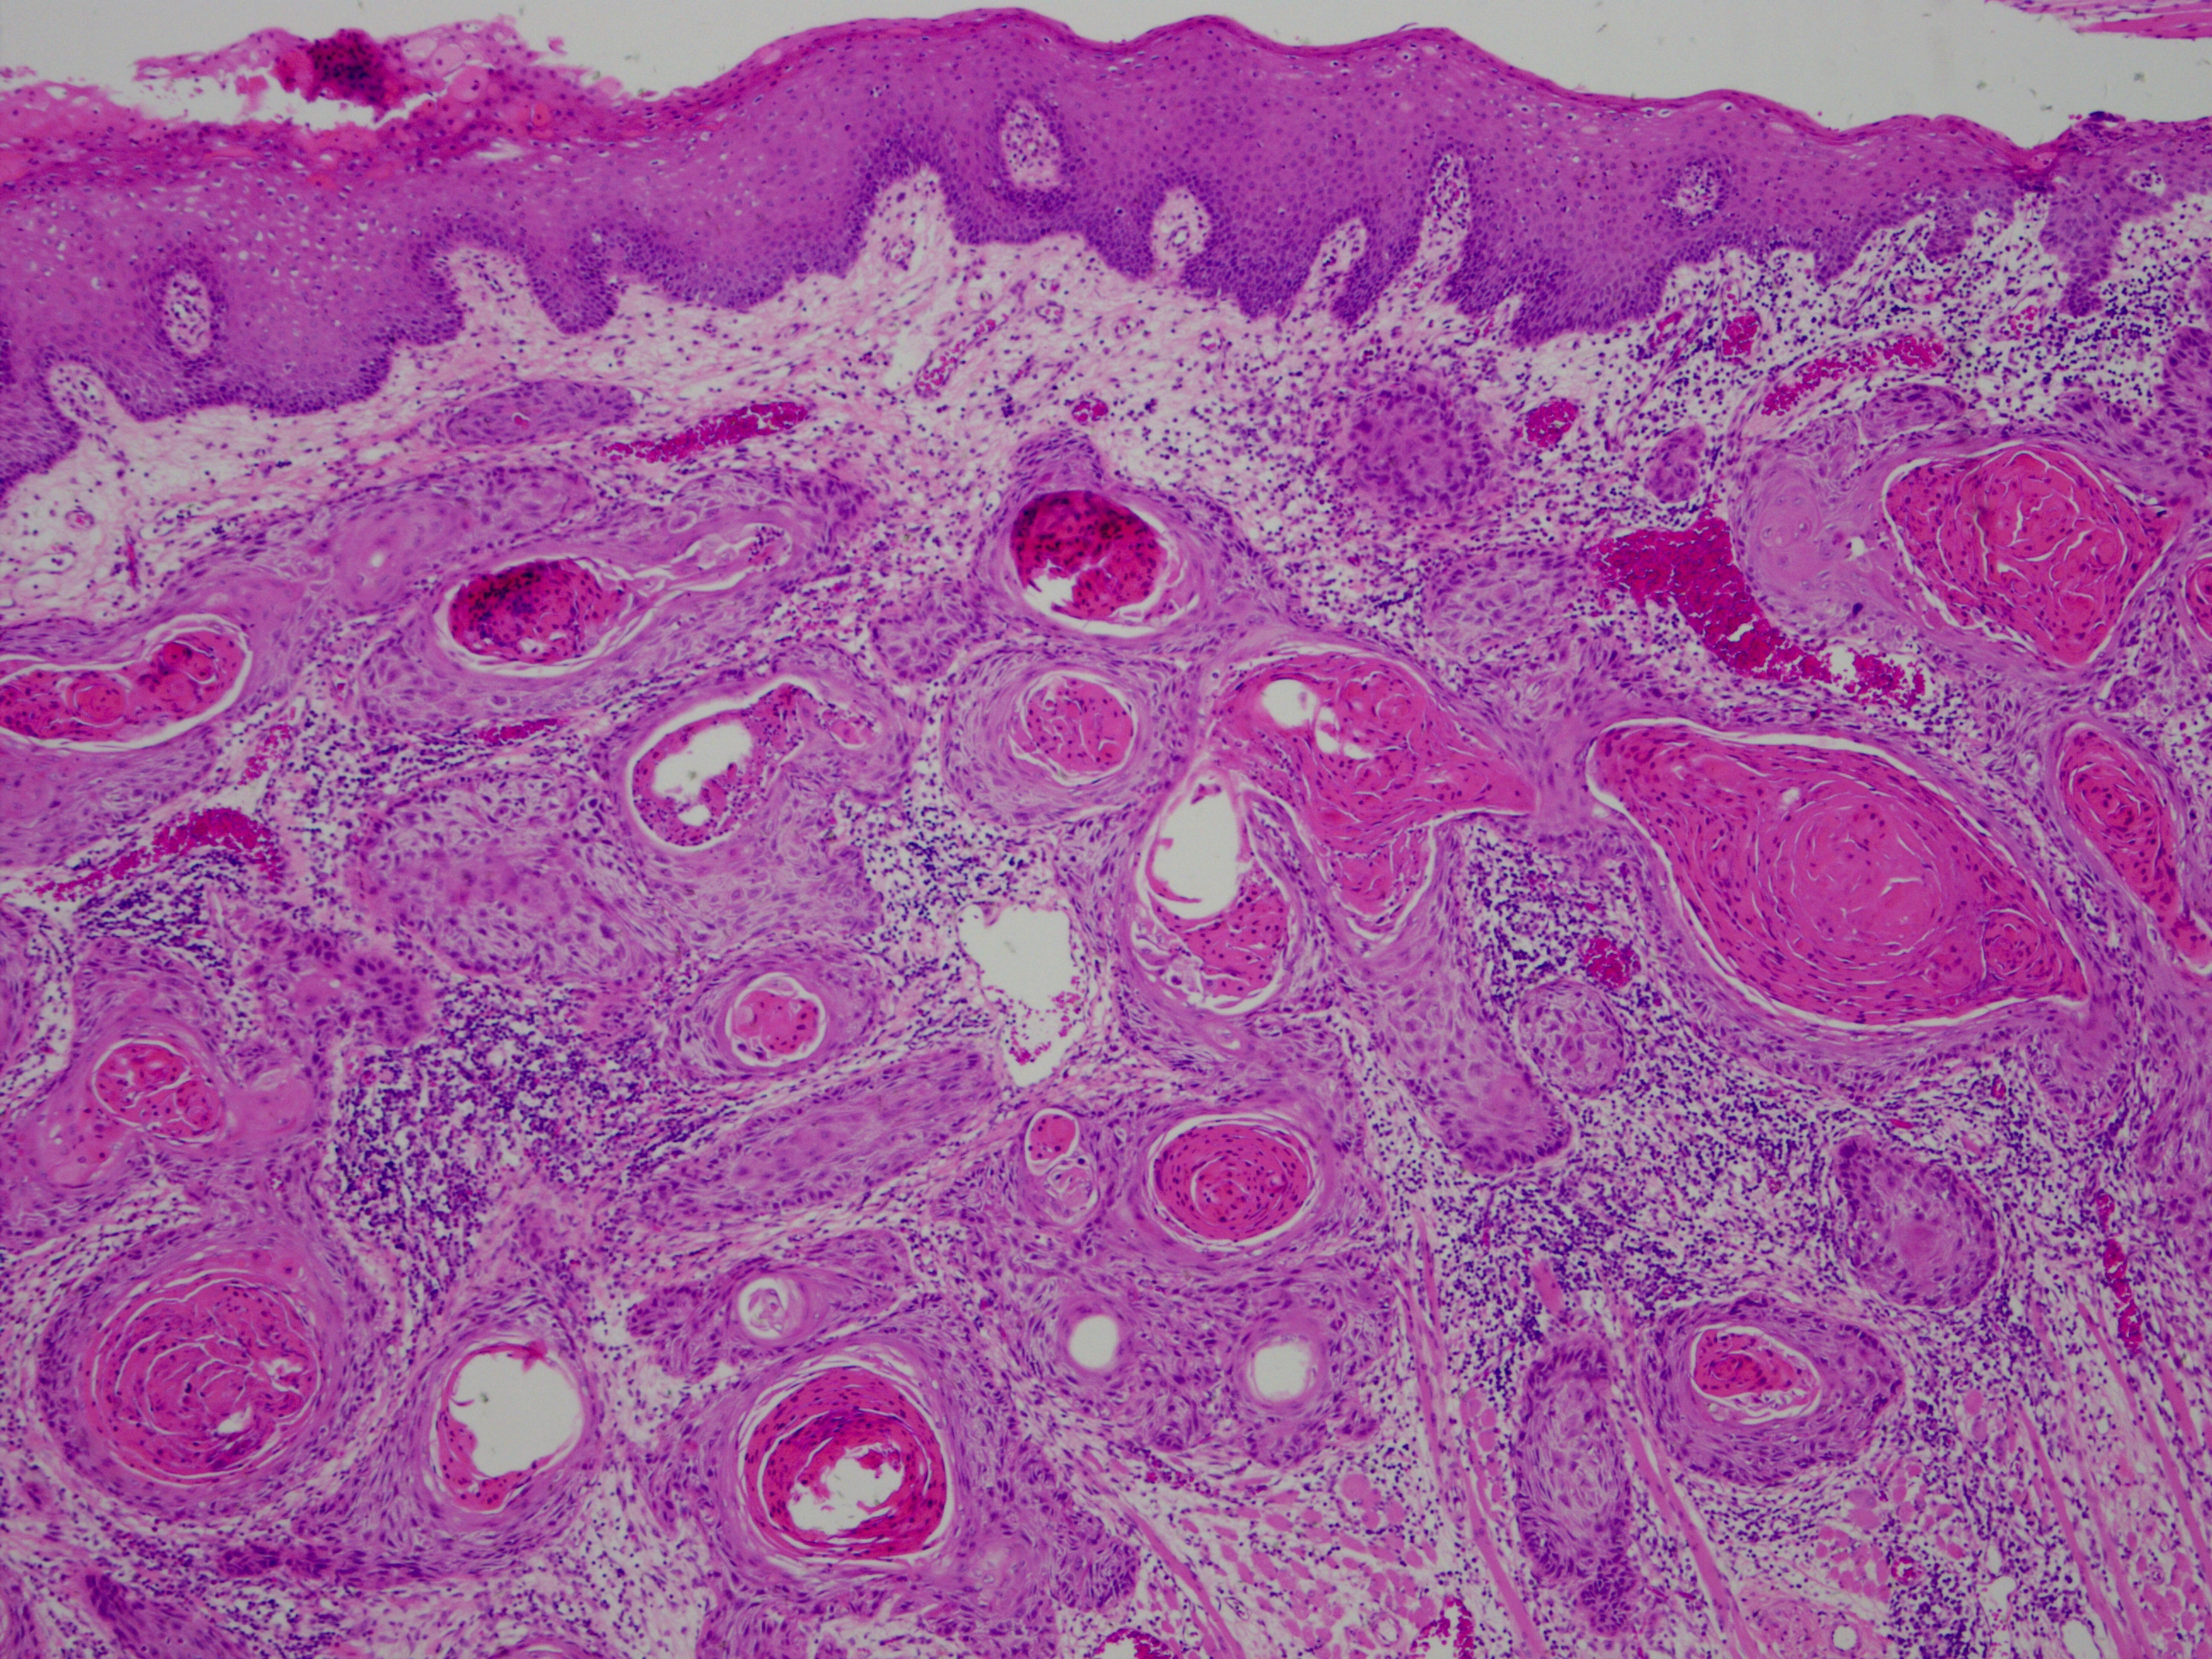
Figure 1. H&E, total magnification 40×.
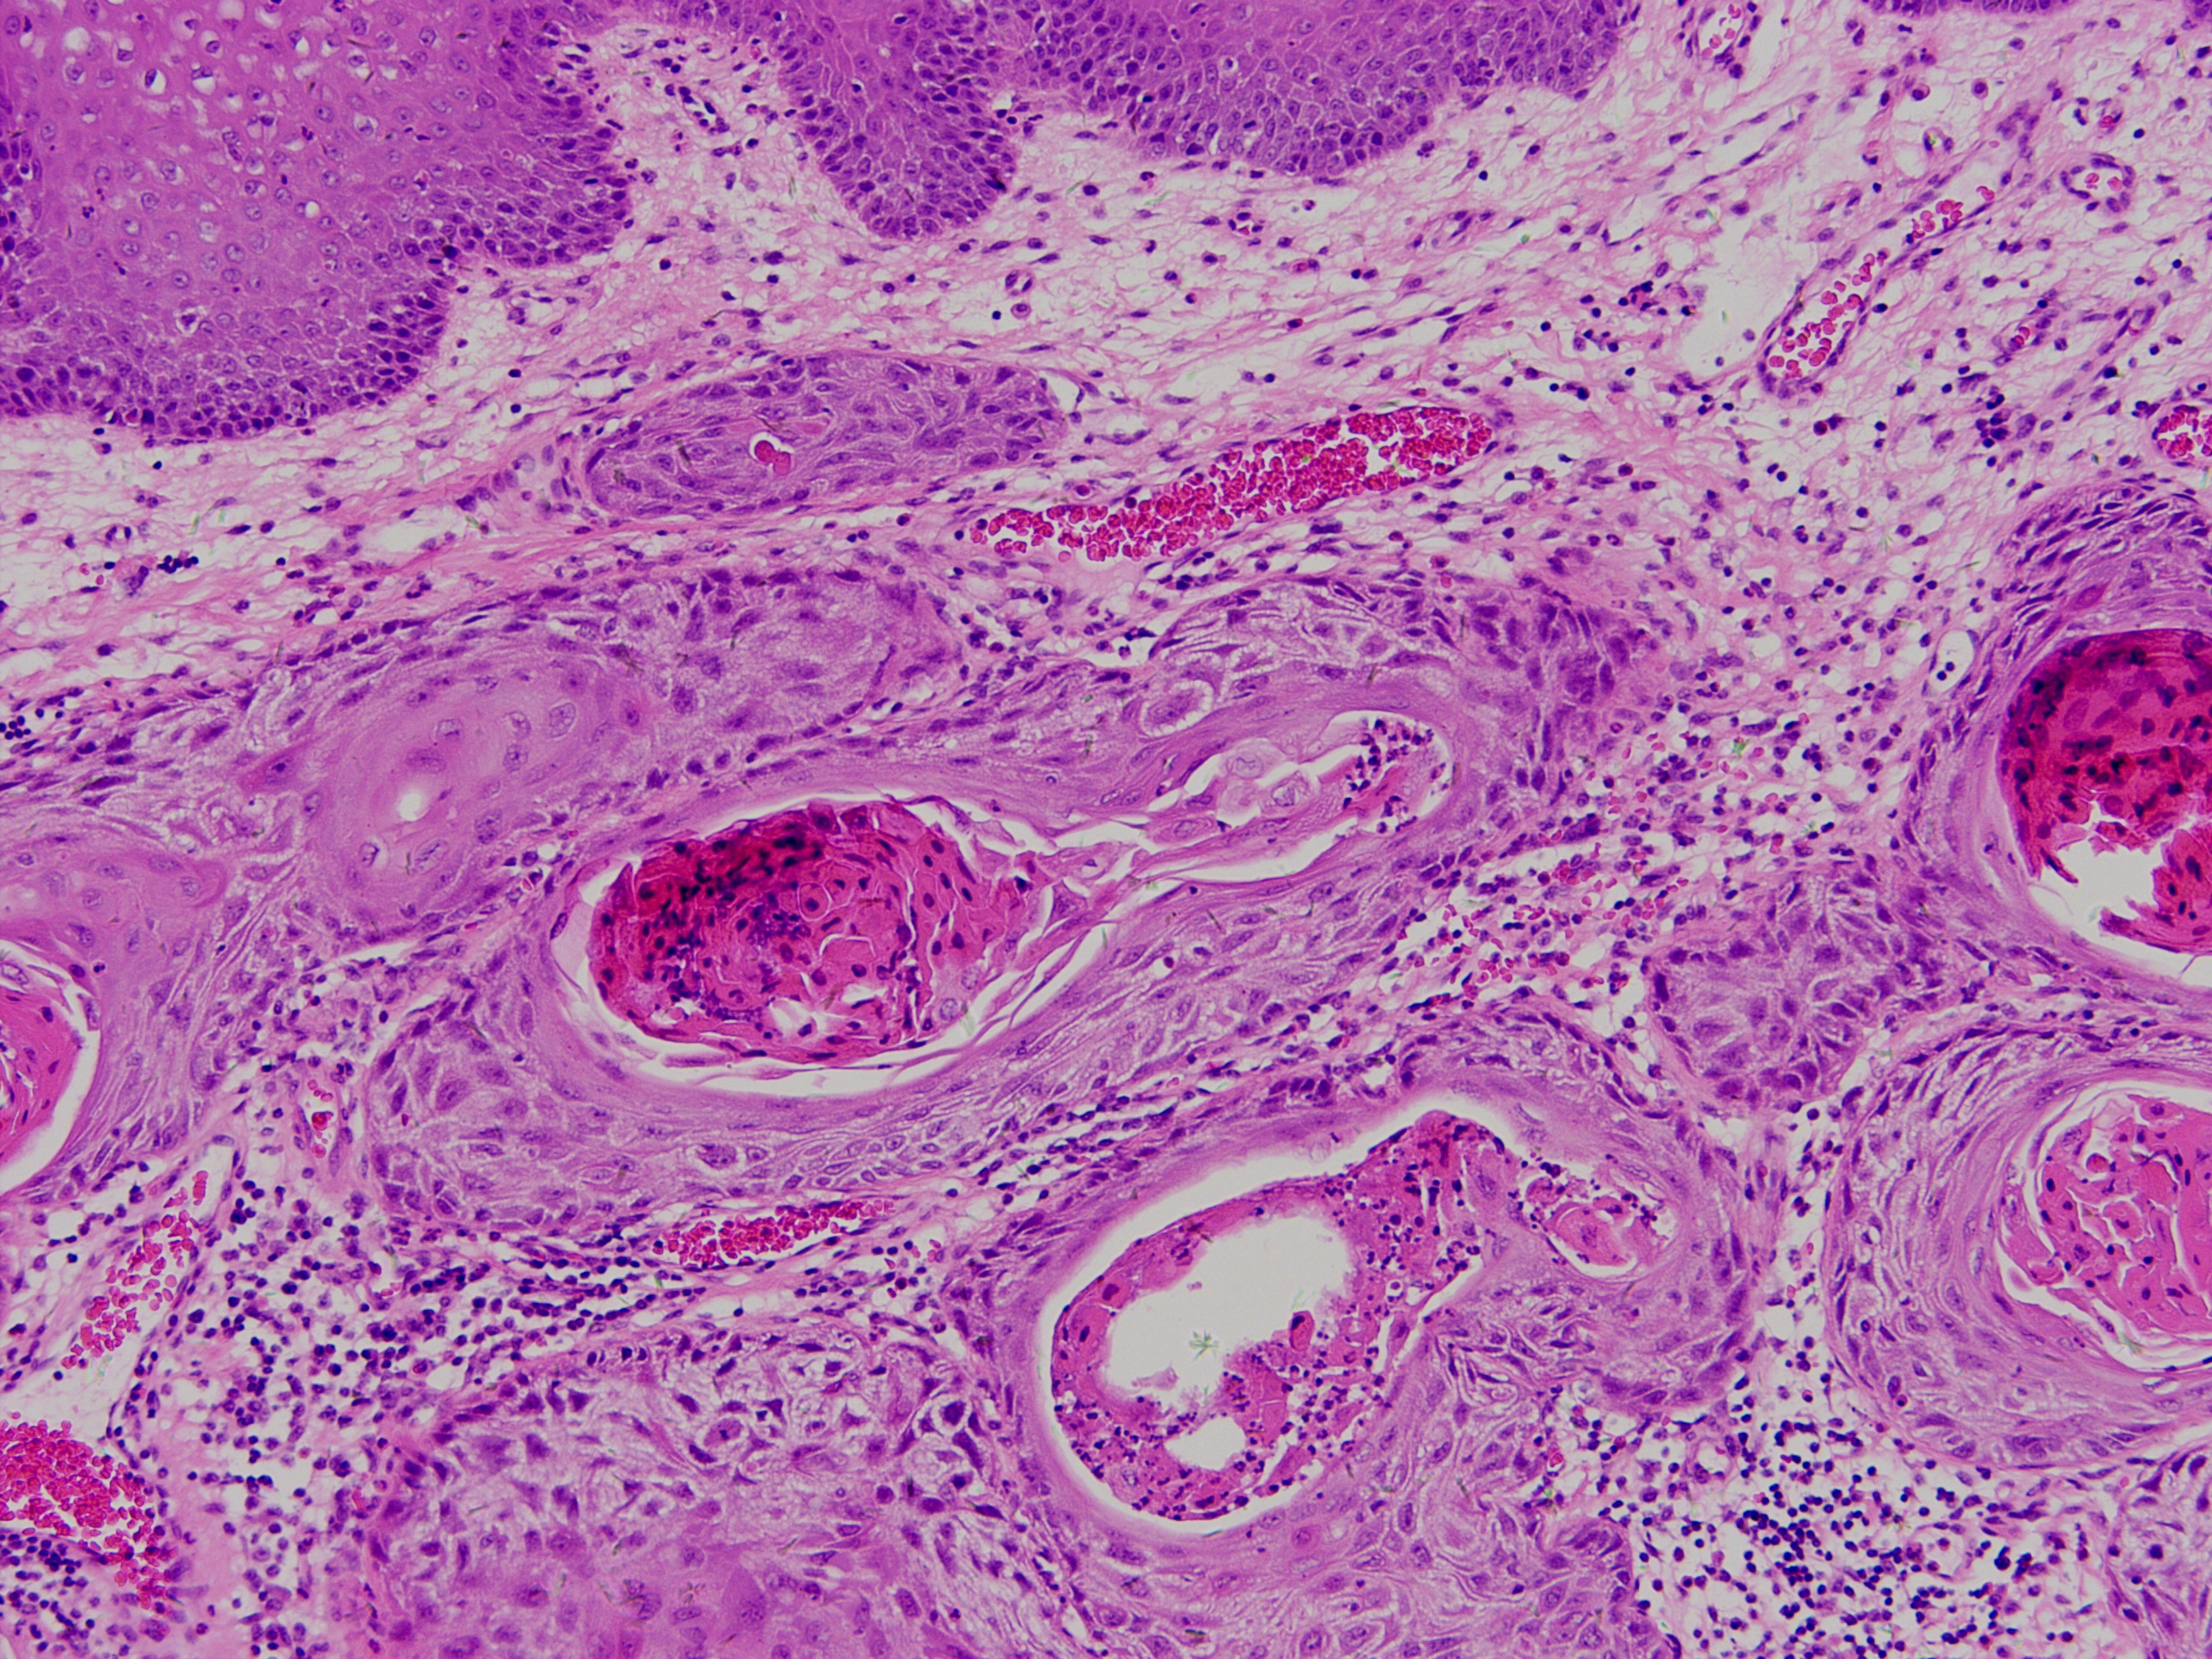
Figure 2. H&E, total magnification 100×.
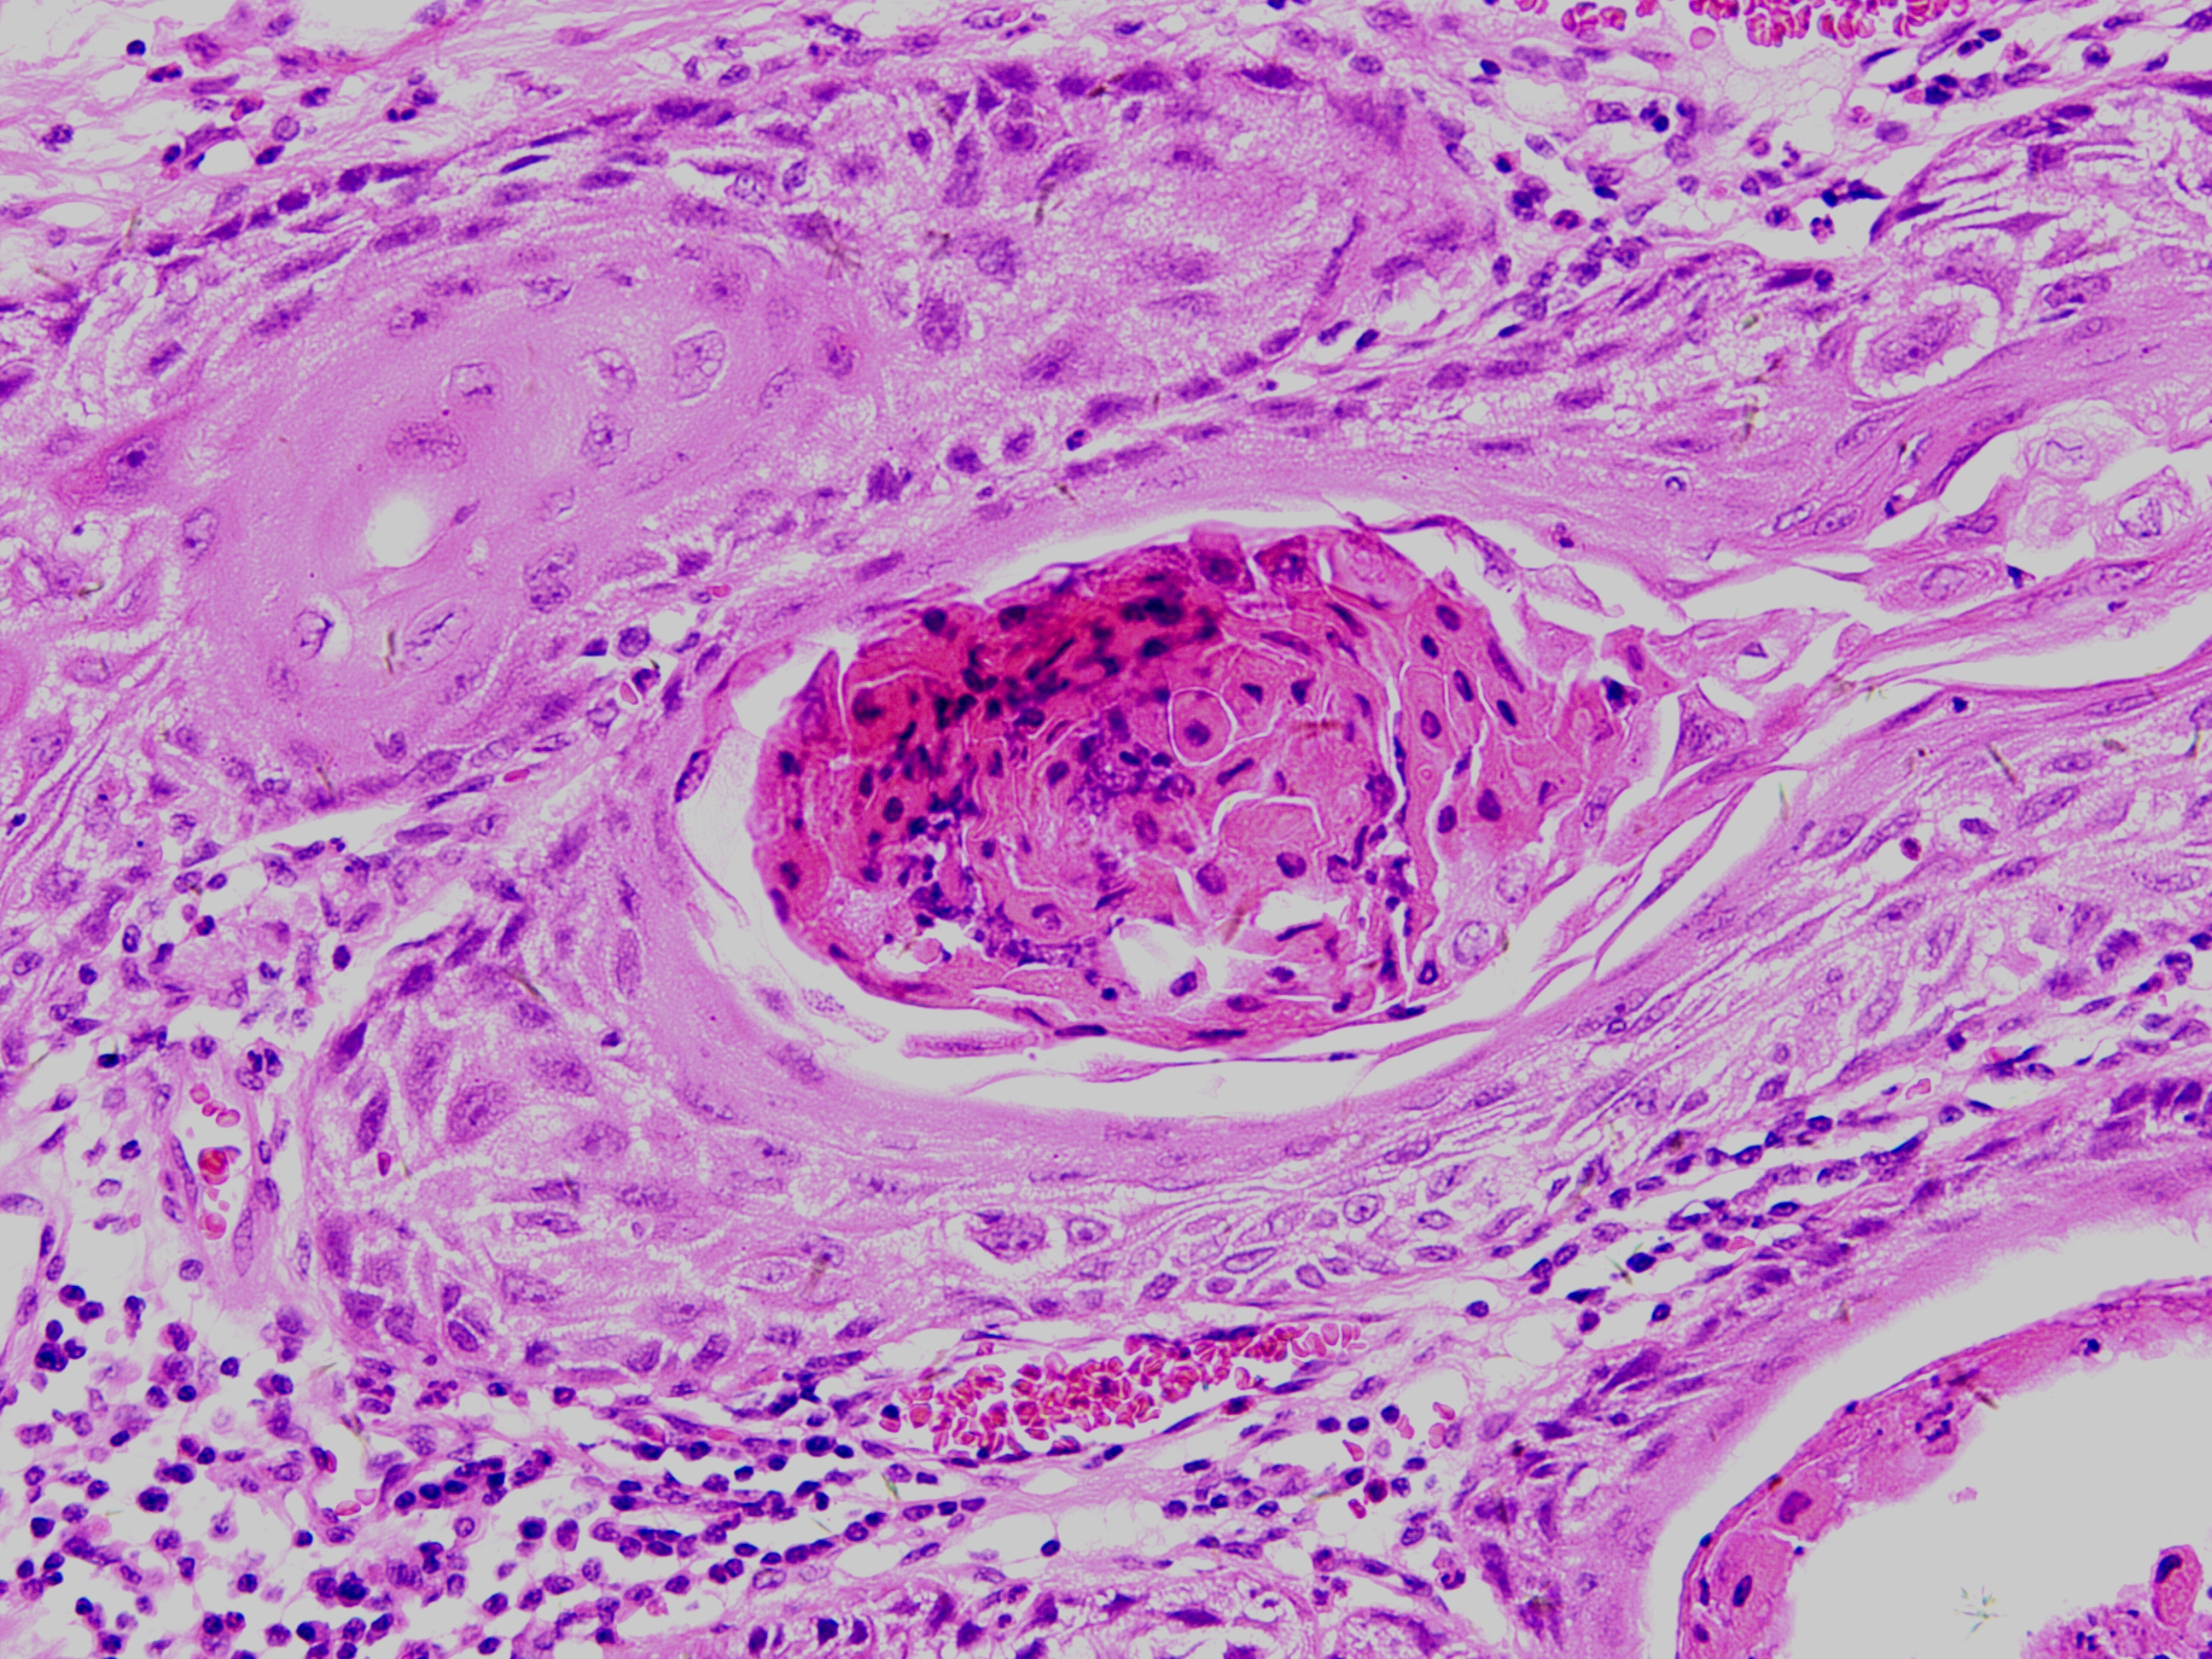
Figure 3. H&E, total magnification 200×.
Light microscopy, hematoxylin and eosin stain, tissue from the tongue. In view is the lesion.
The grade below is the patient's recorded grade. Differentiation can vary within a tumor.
{
  "diagnosis": "squamous cell carcinoma",
  "differentiation": "moderately differentiated"
}